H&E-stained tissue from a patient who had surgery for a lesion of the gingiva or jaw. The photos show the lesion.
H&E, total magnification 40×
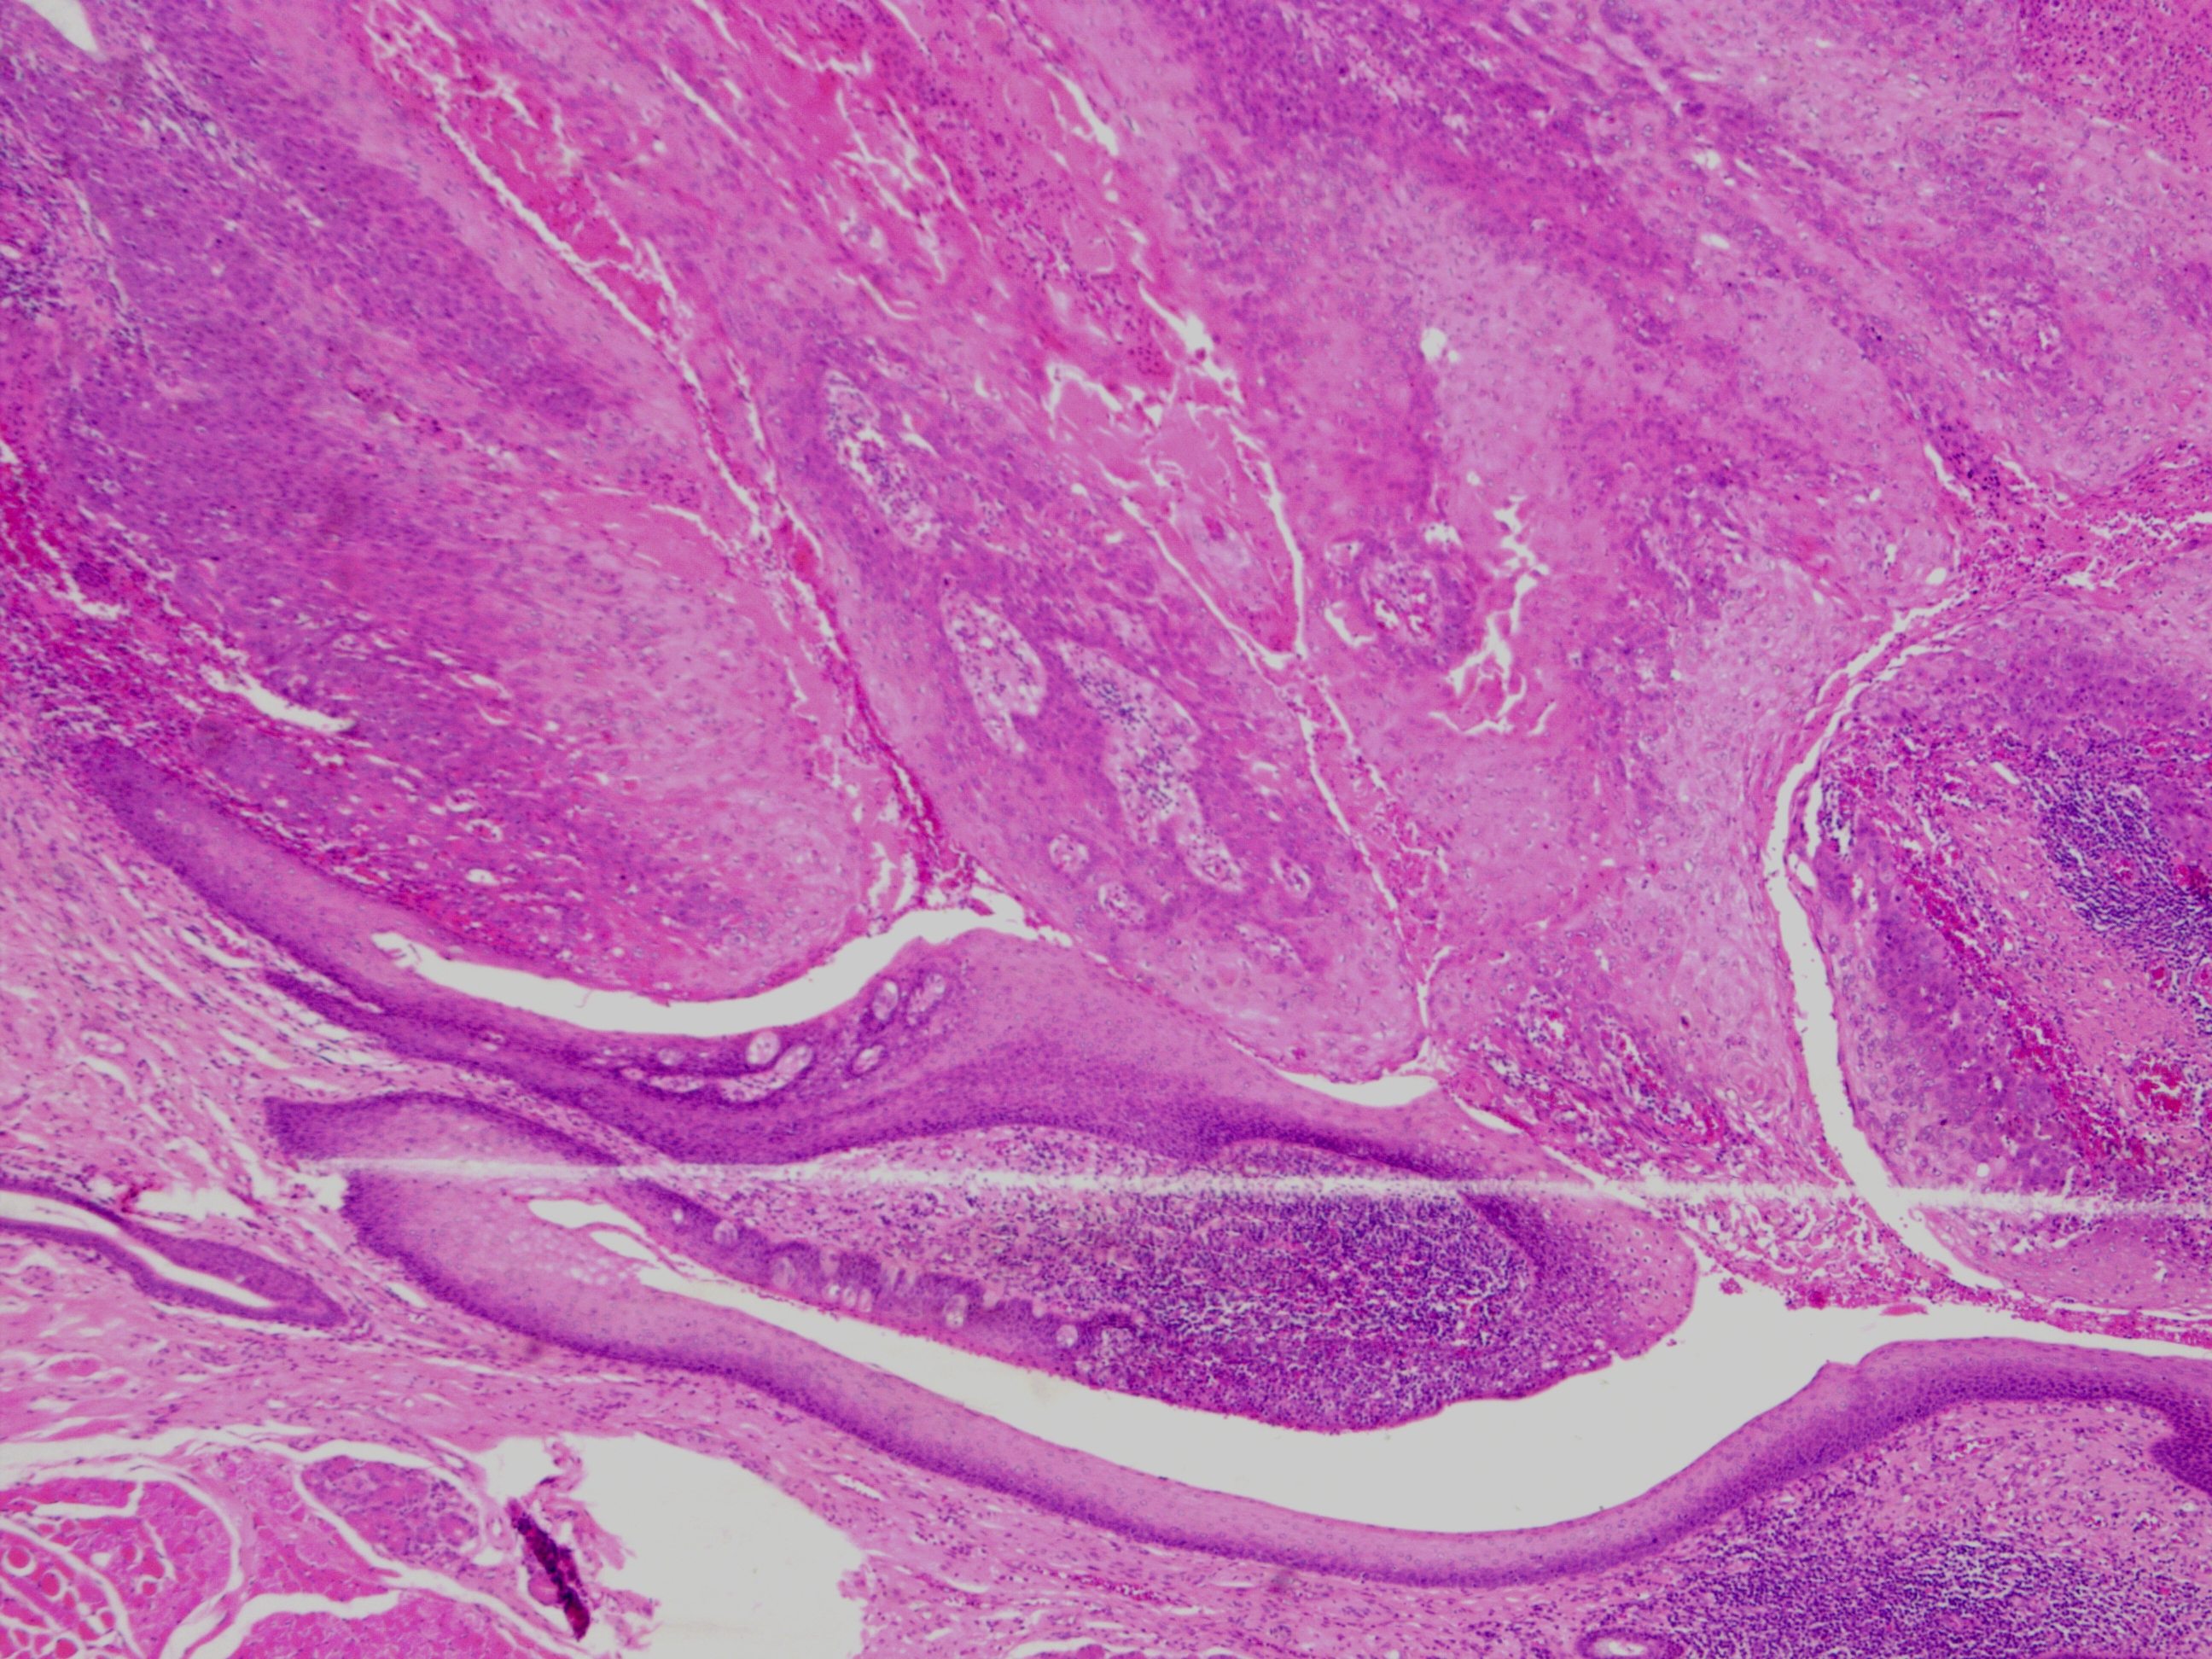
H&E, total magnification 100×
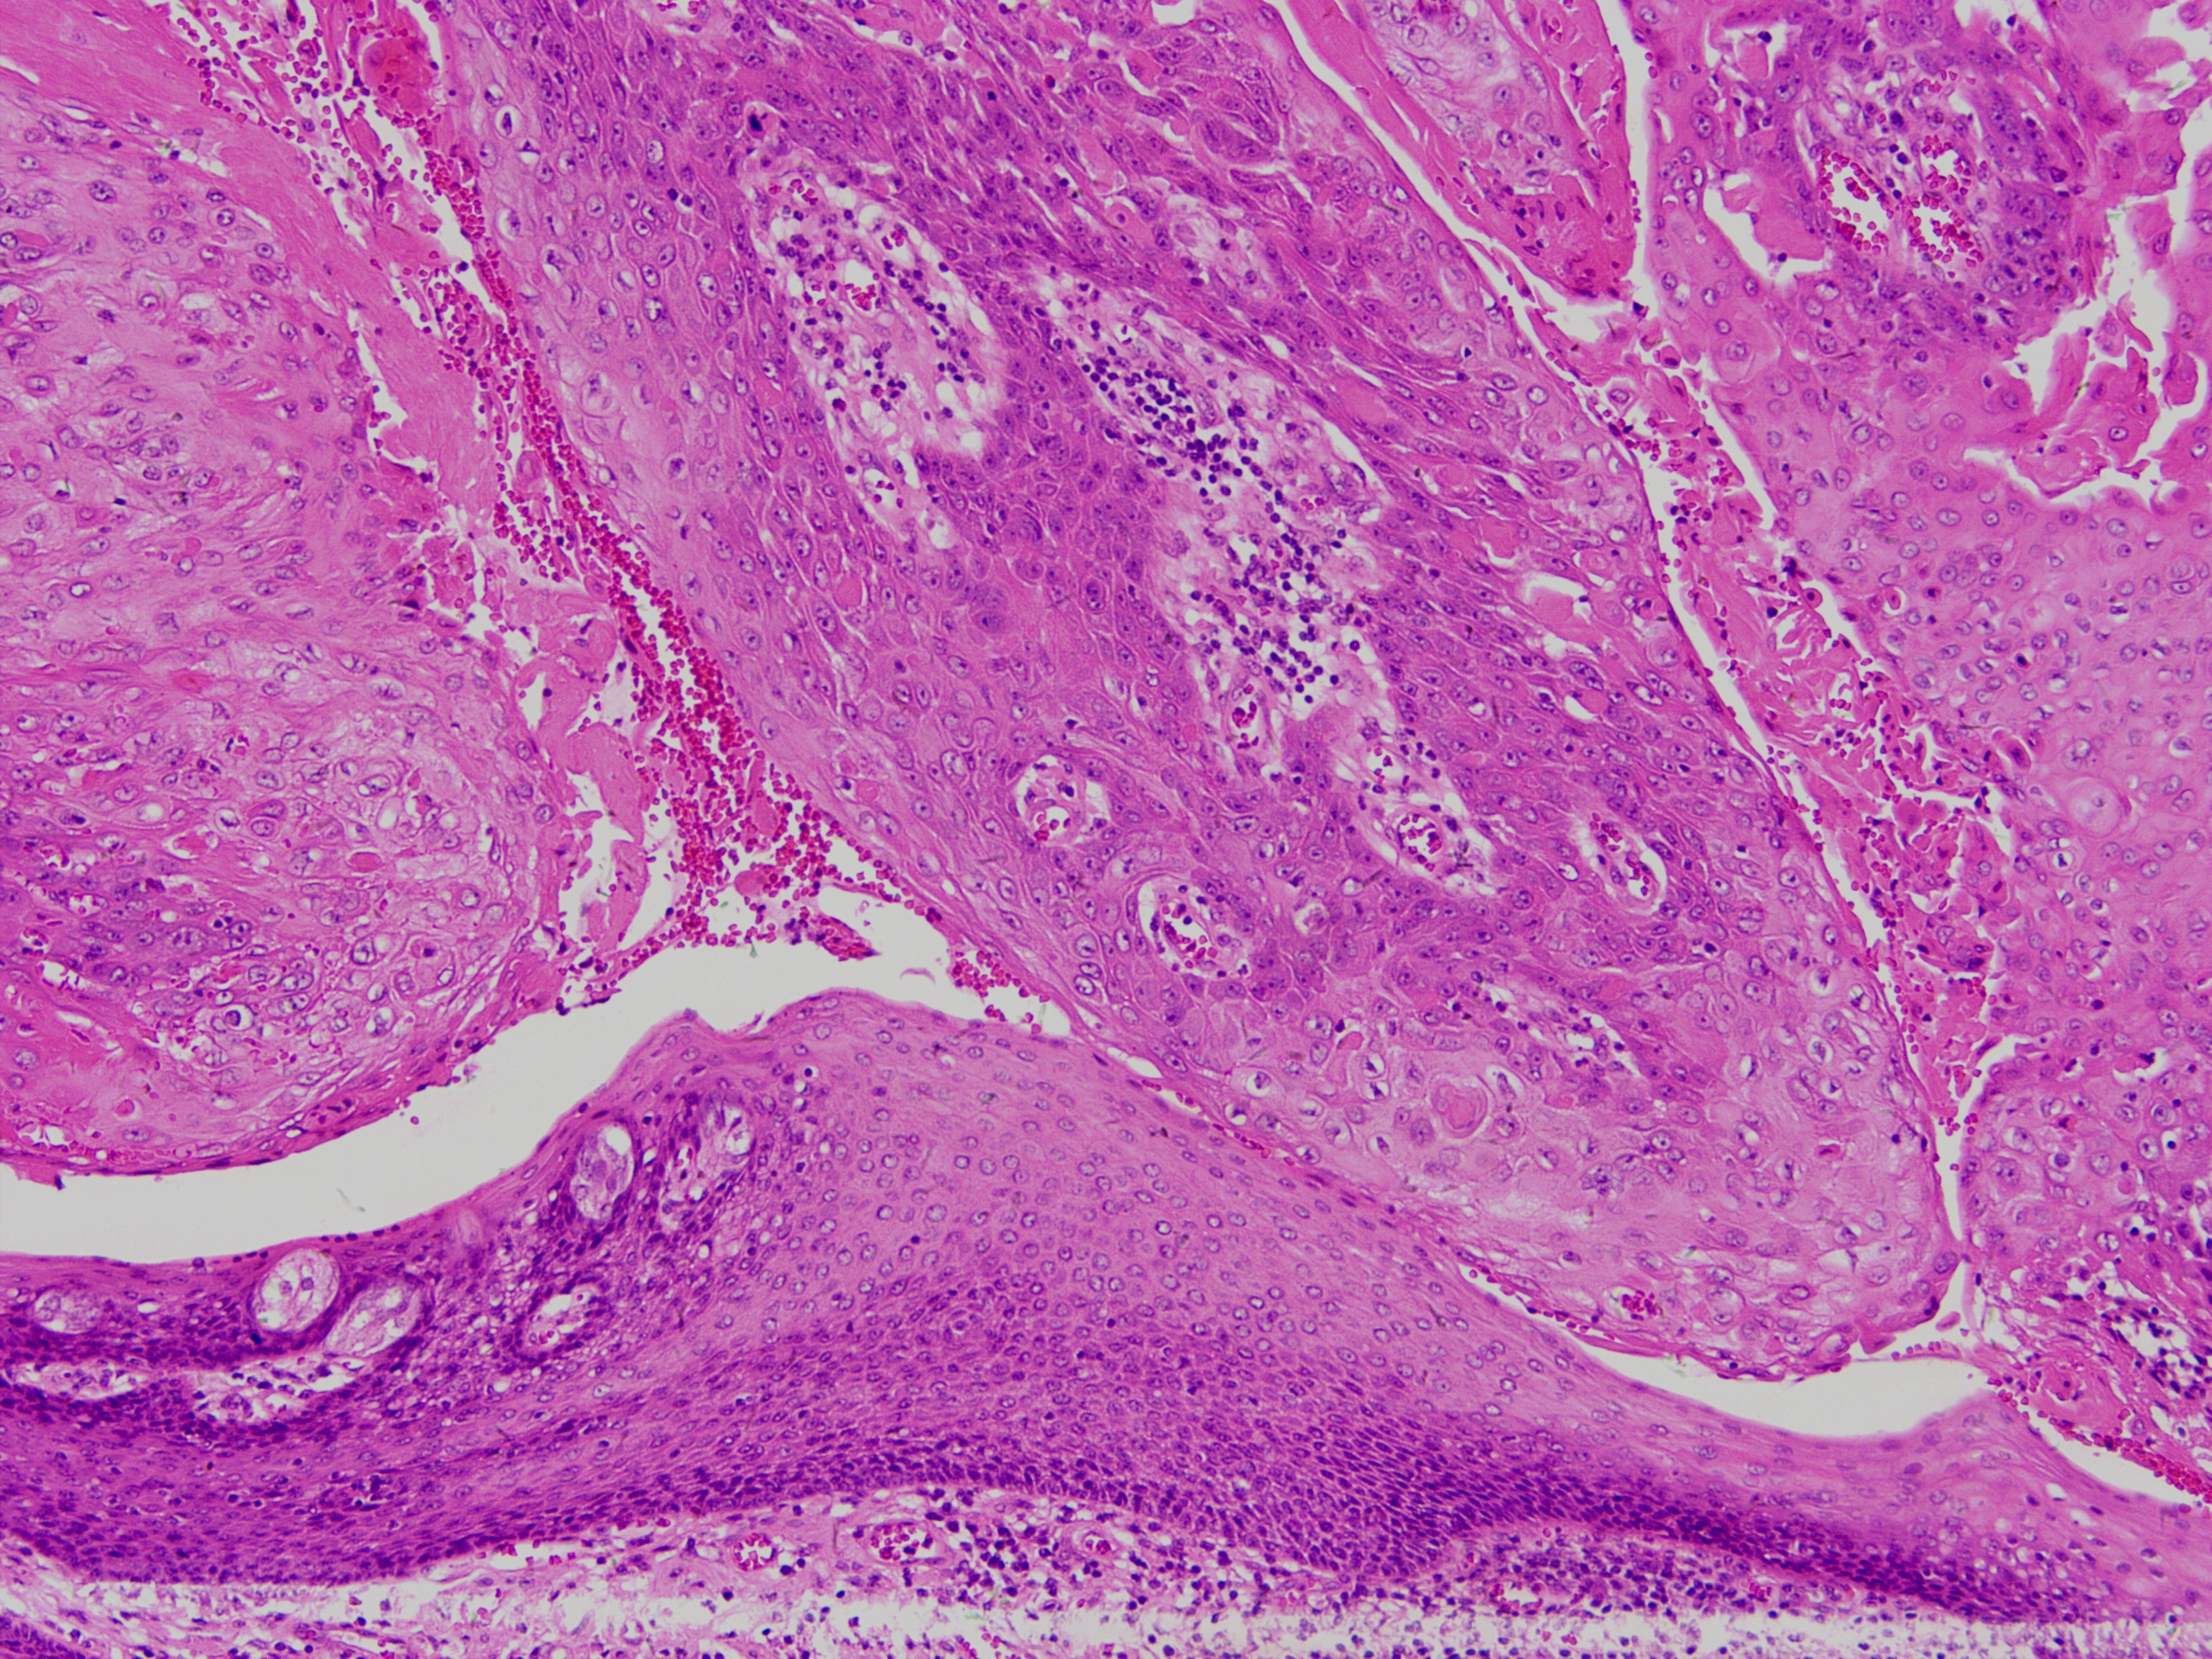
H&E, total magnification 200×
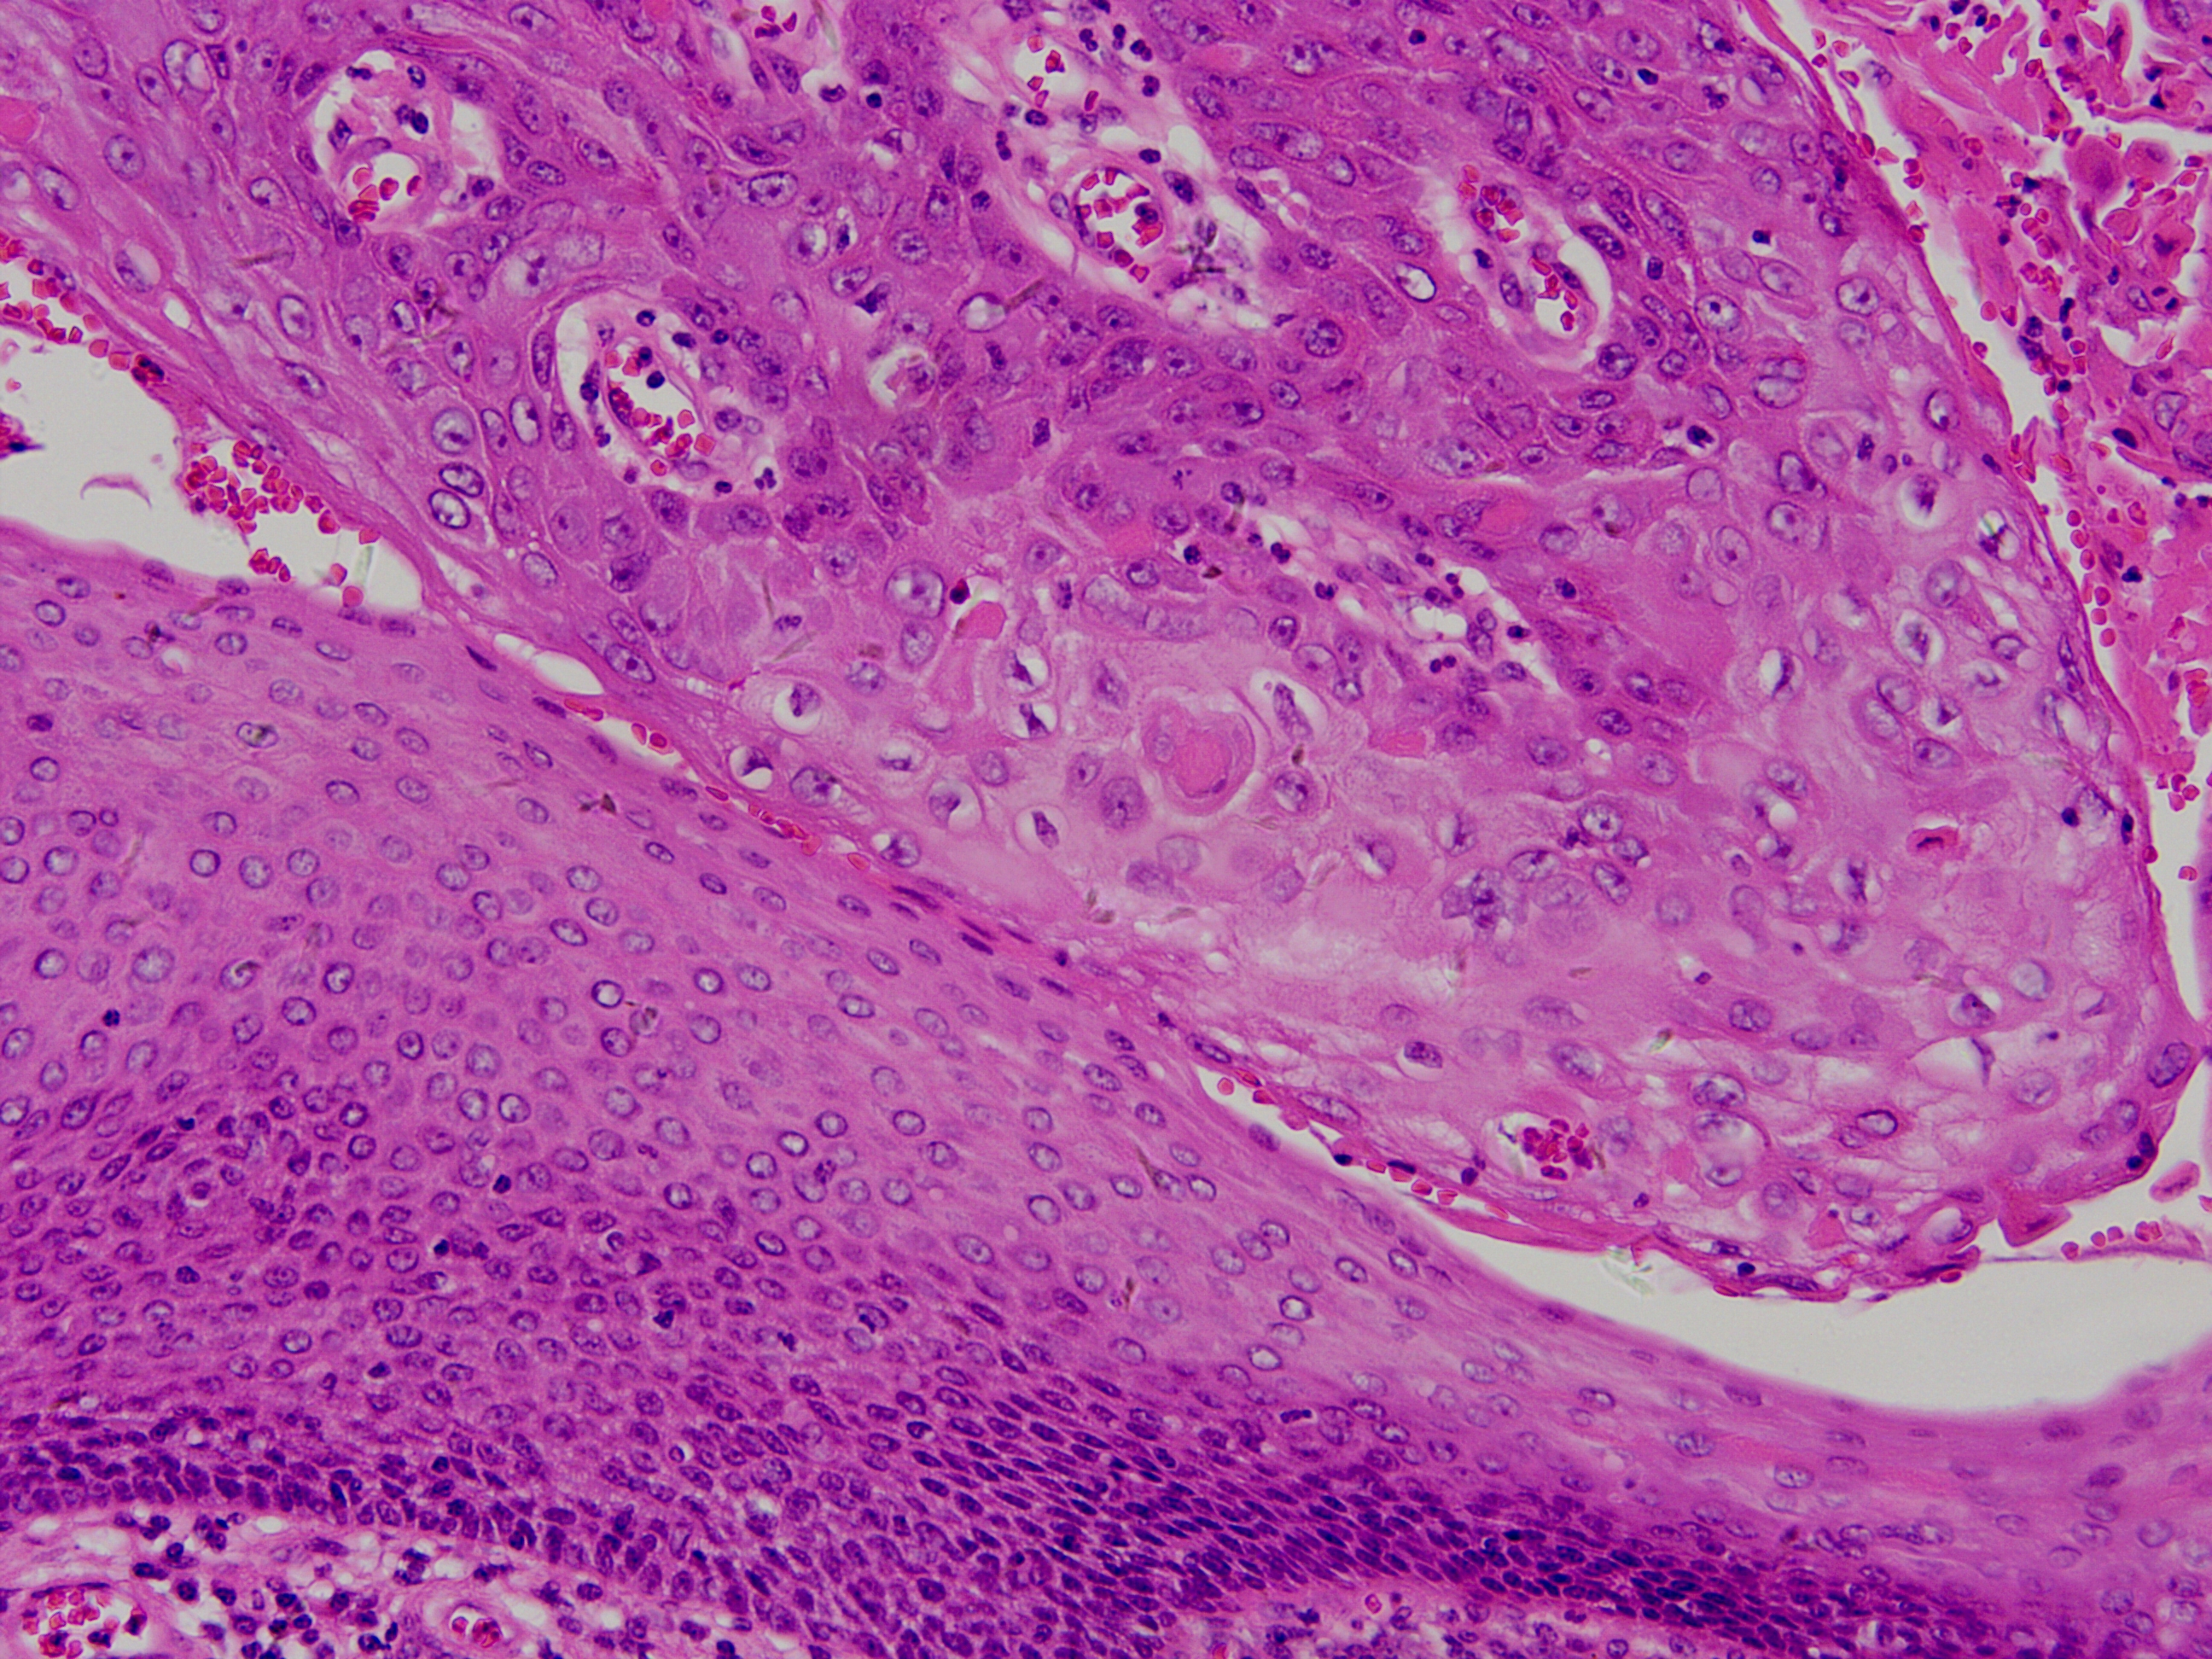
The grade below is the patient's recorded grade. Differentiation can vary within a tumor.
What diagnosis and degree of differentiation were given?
Squamous cell carcinoma, moderately differentiated.